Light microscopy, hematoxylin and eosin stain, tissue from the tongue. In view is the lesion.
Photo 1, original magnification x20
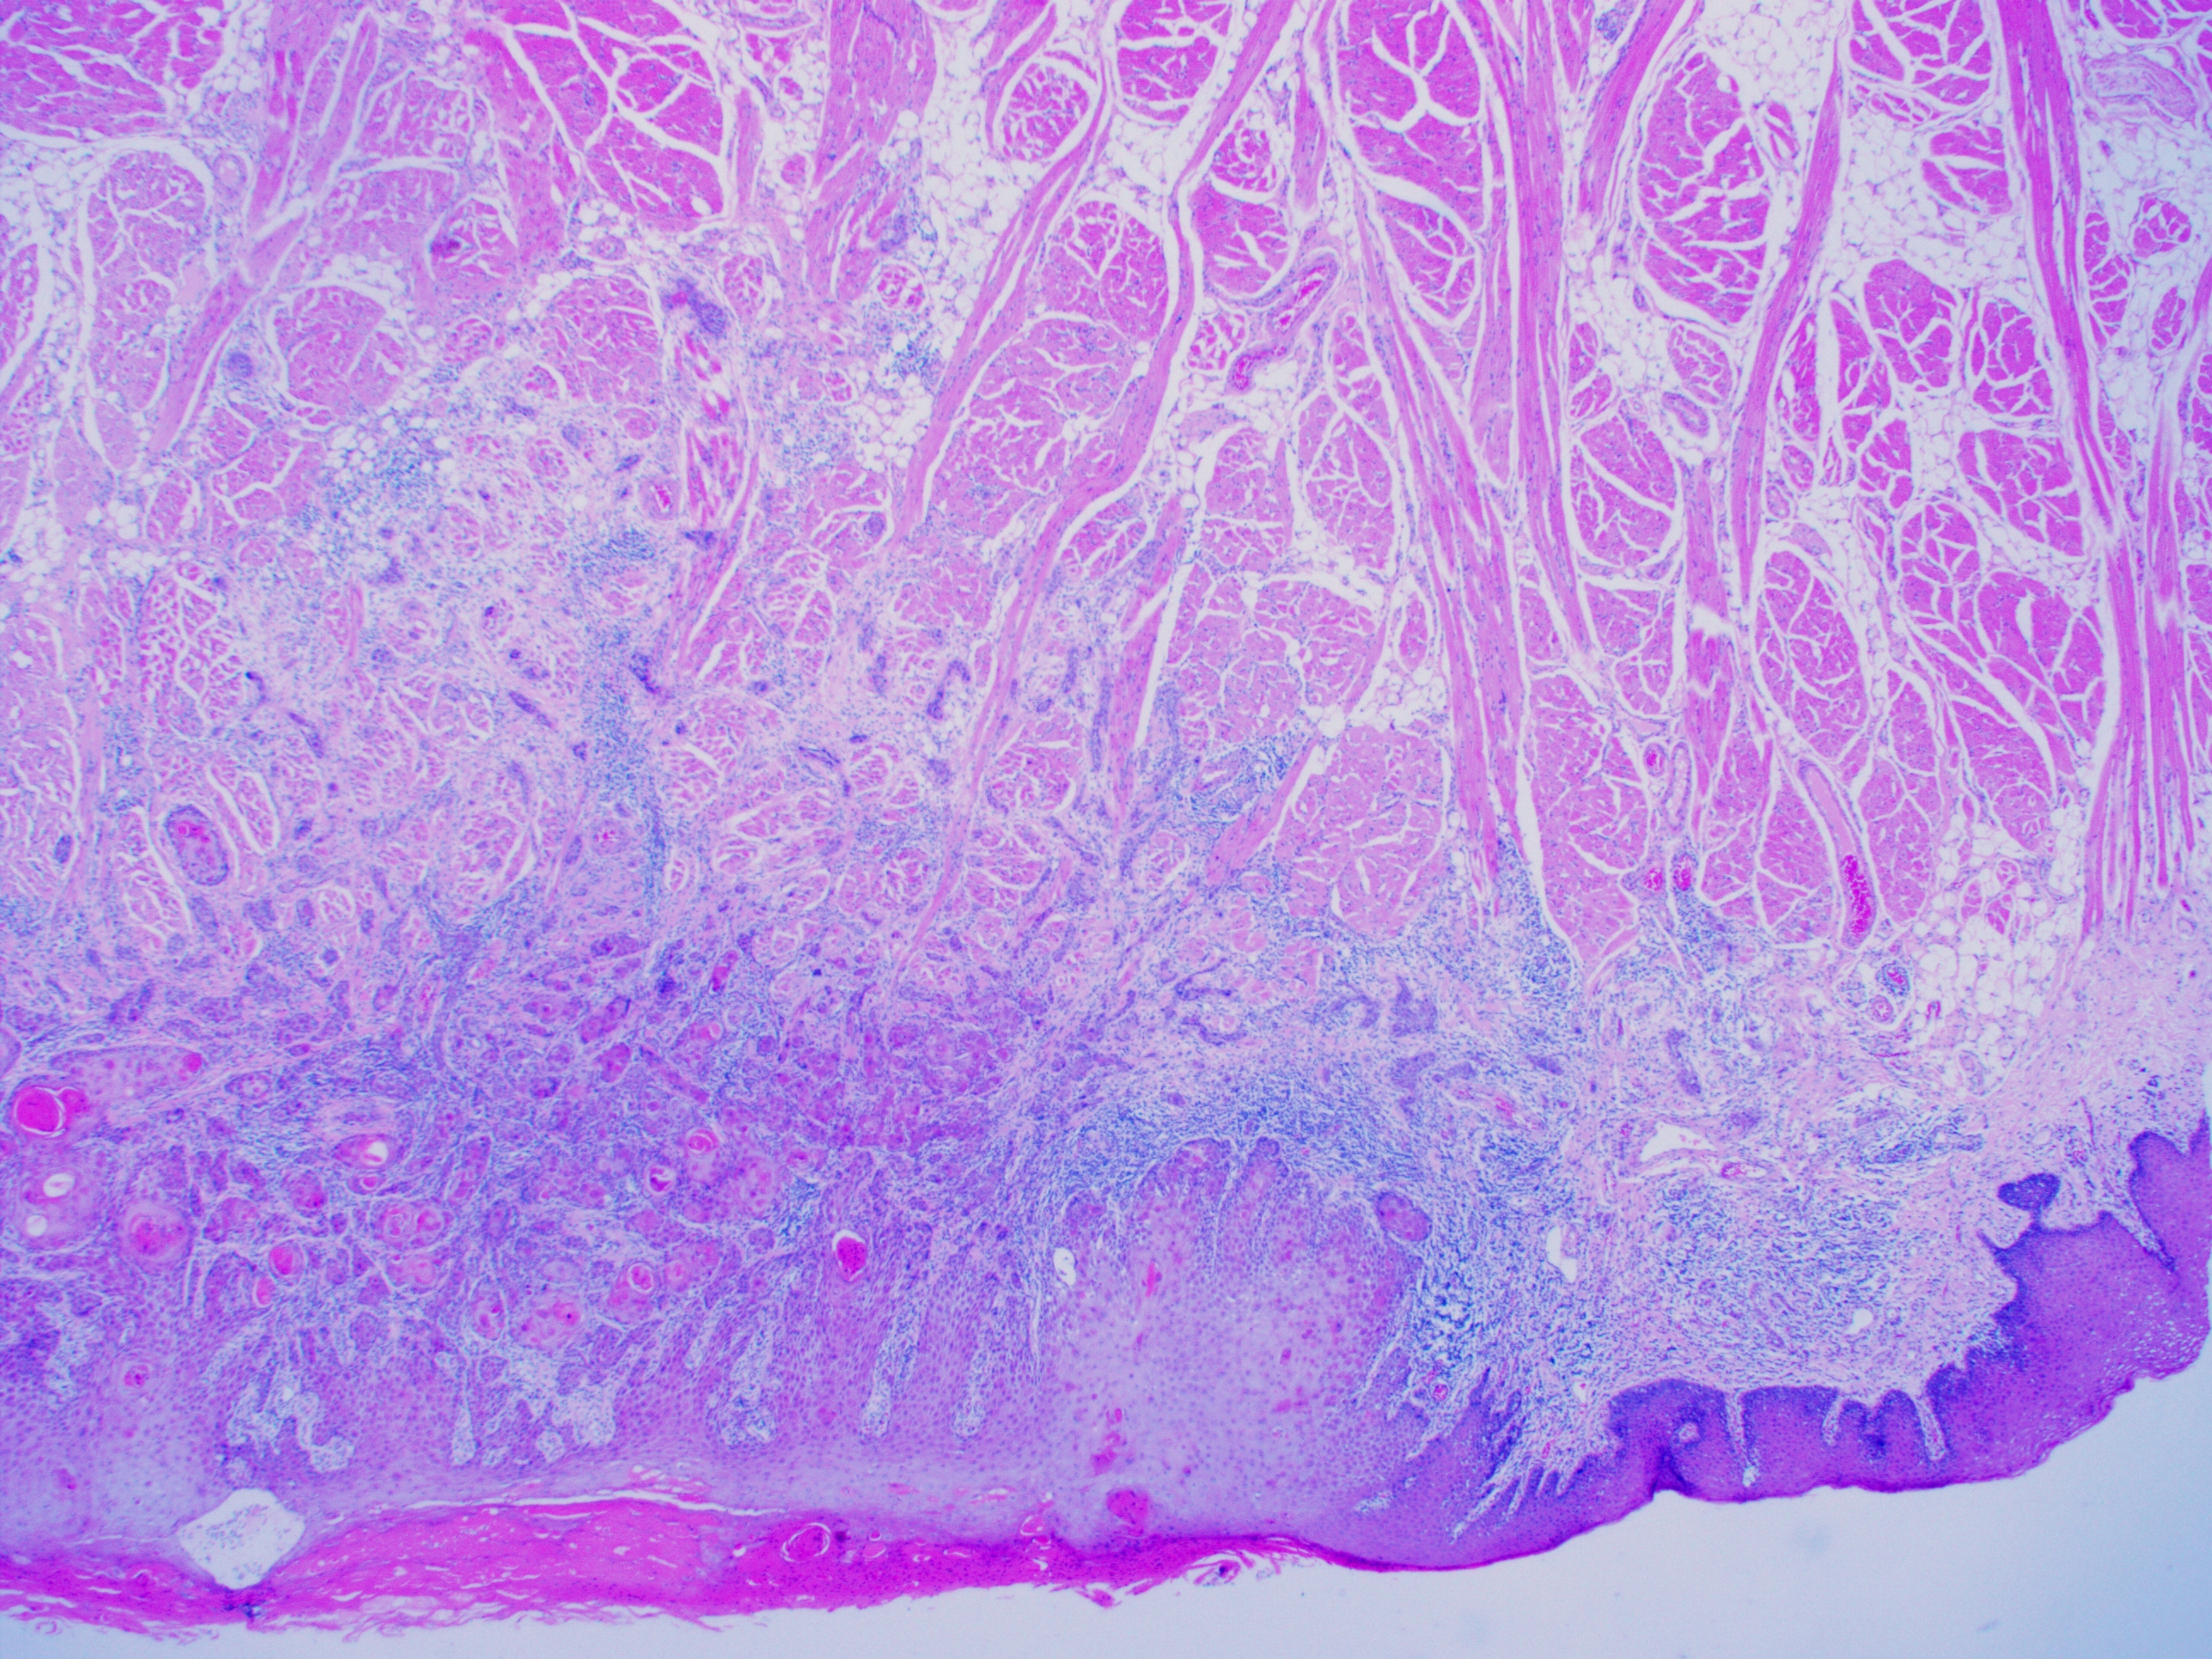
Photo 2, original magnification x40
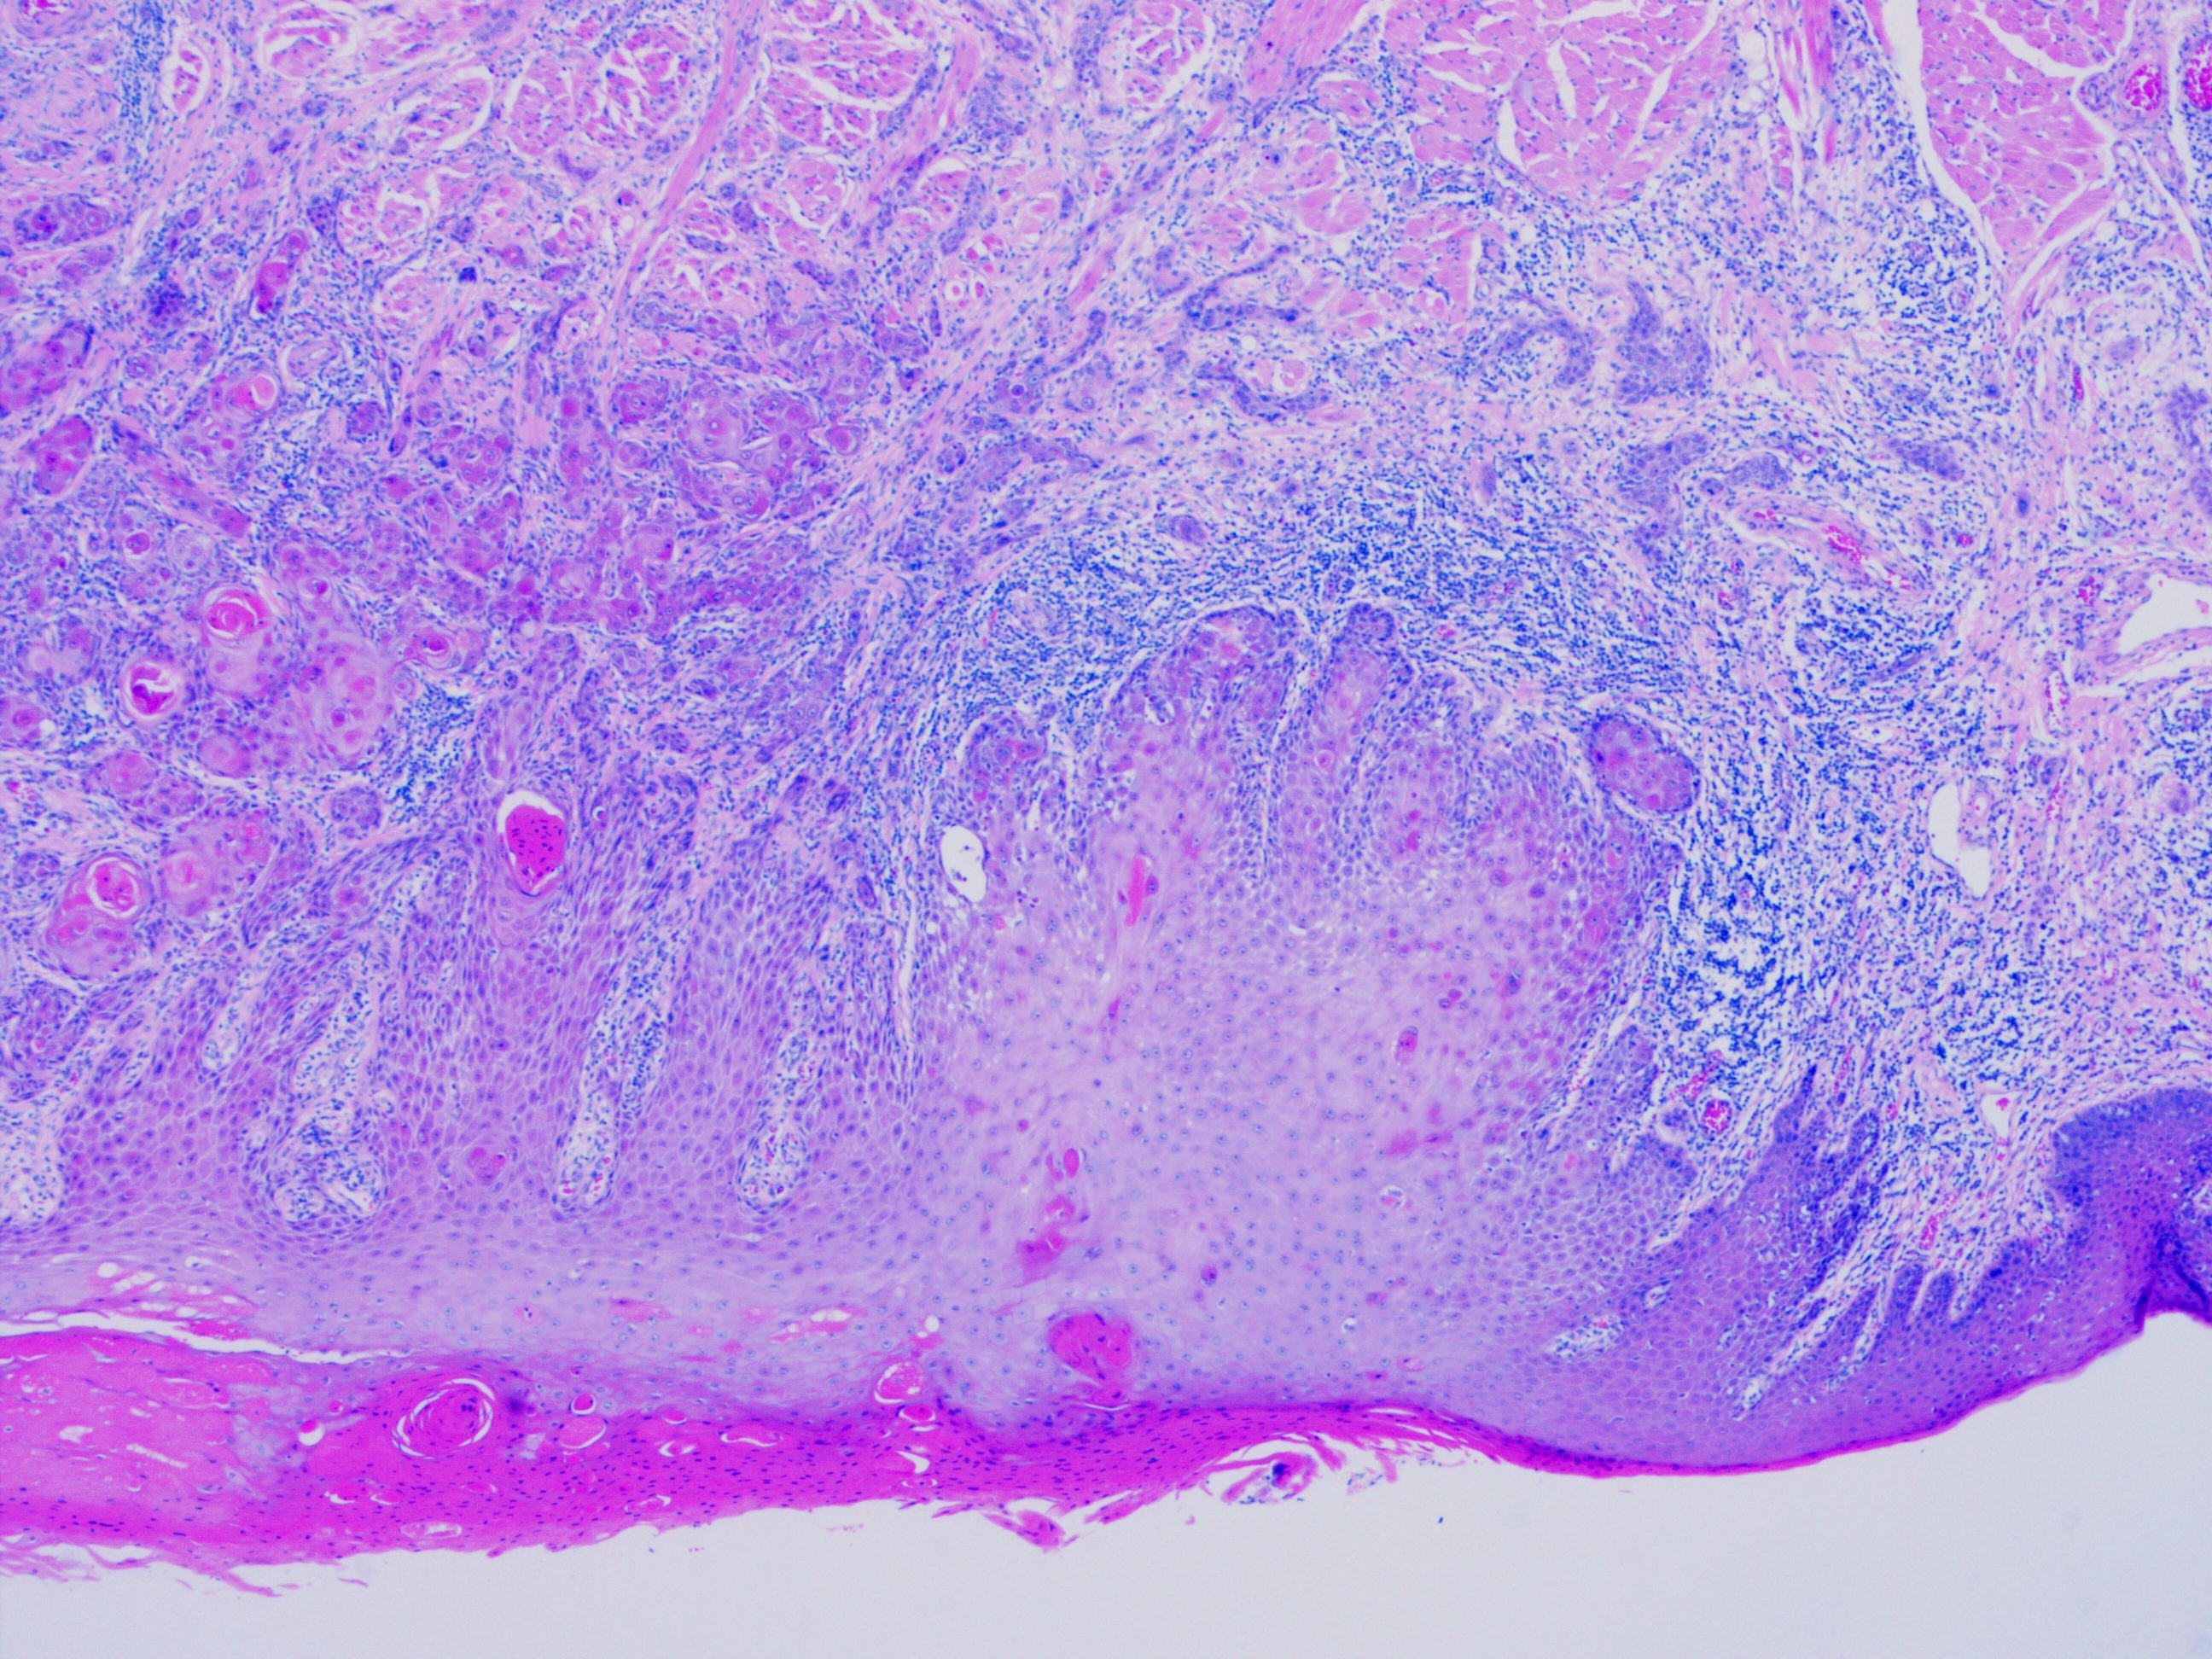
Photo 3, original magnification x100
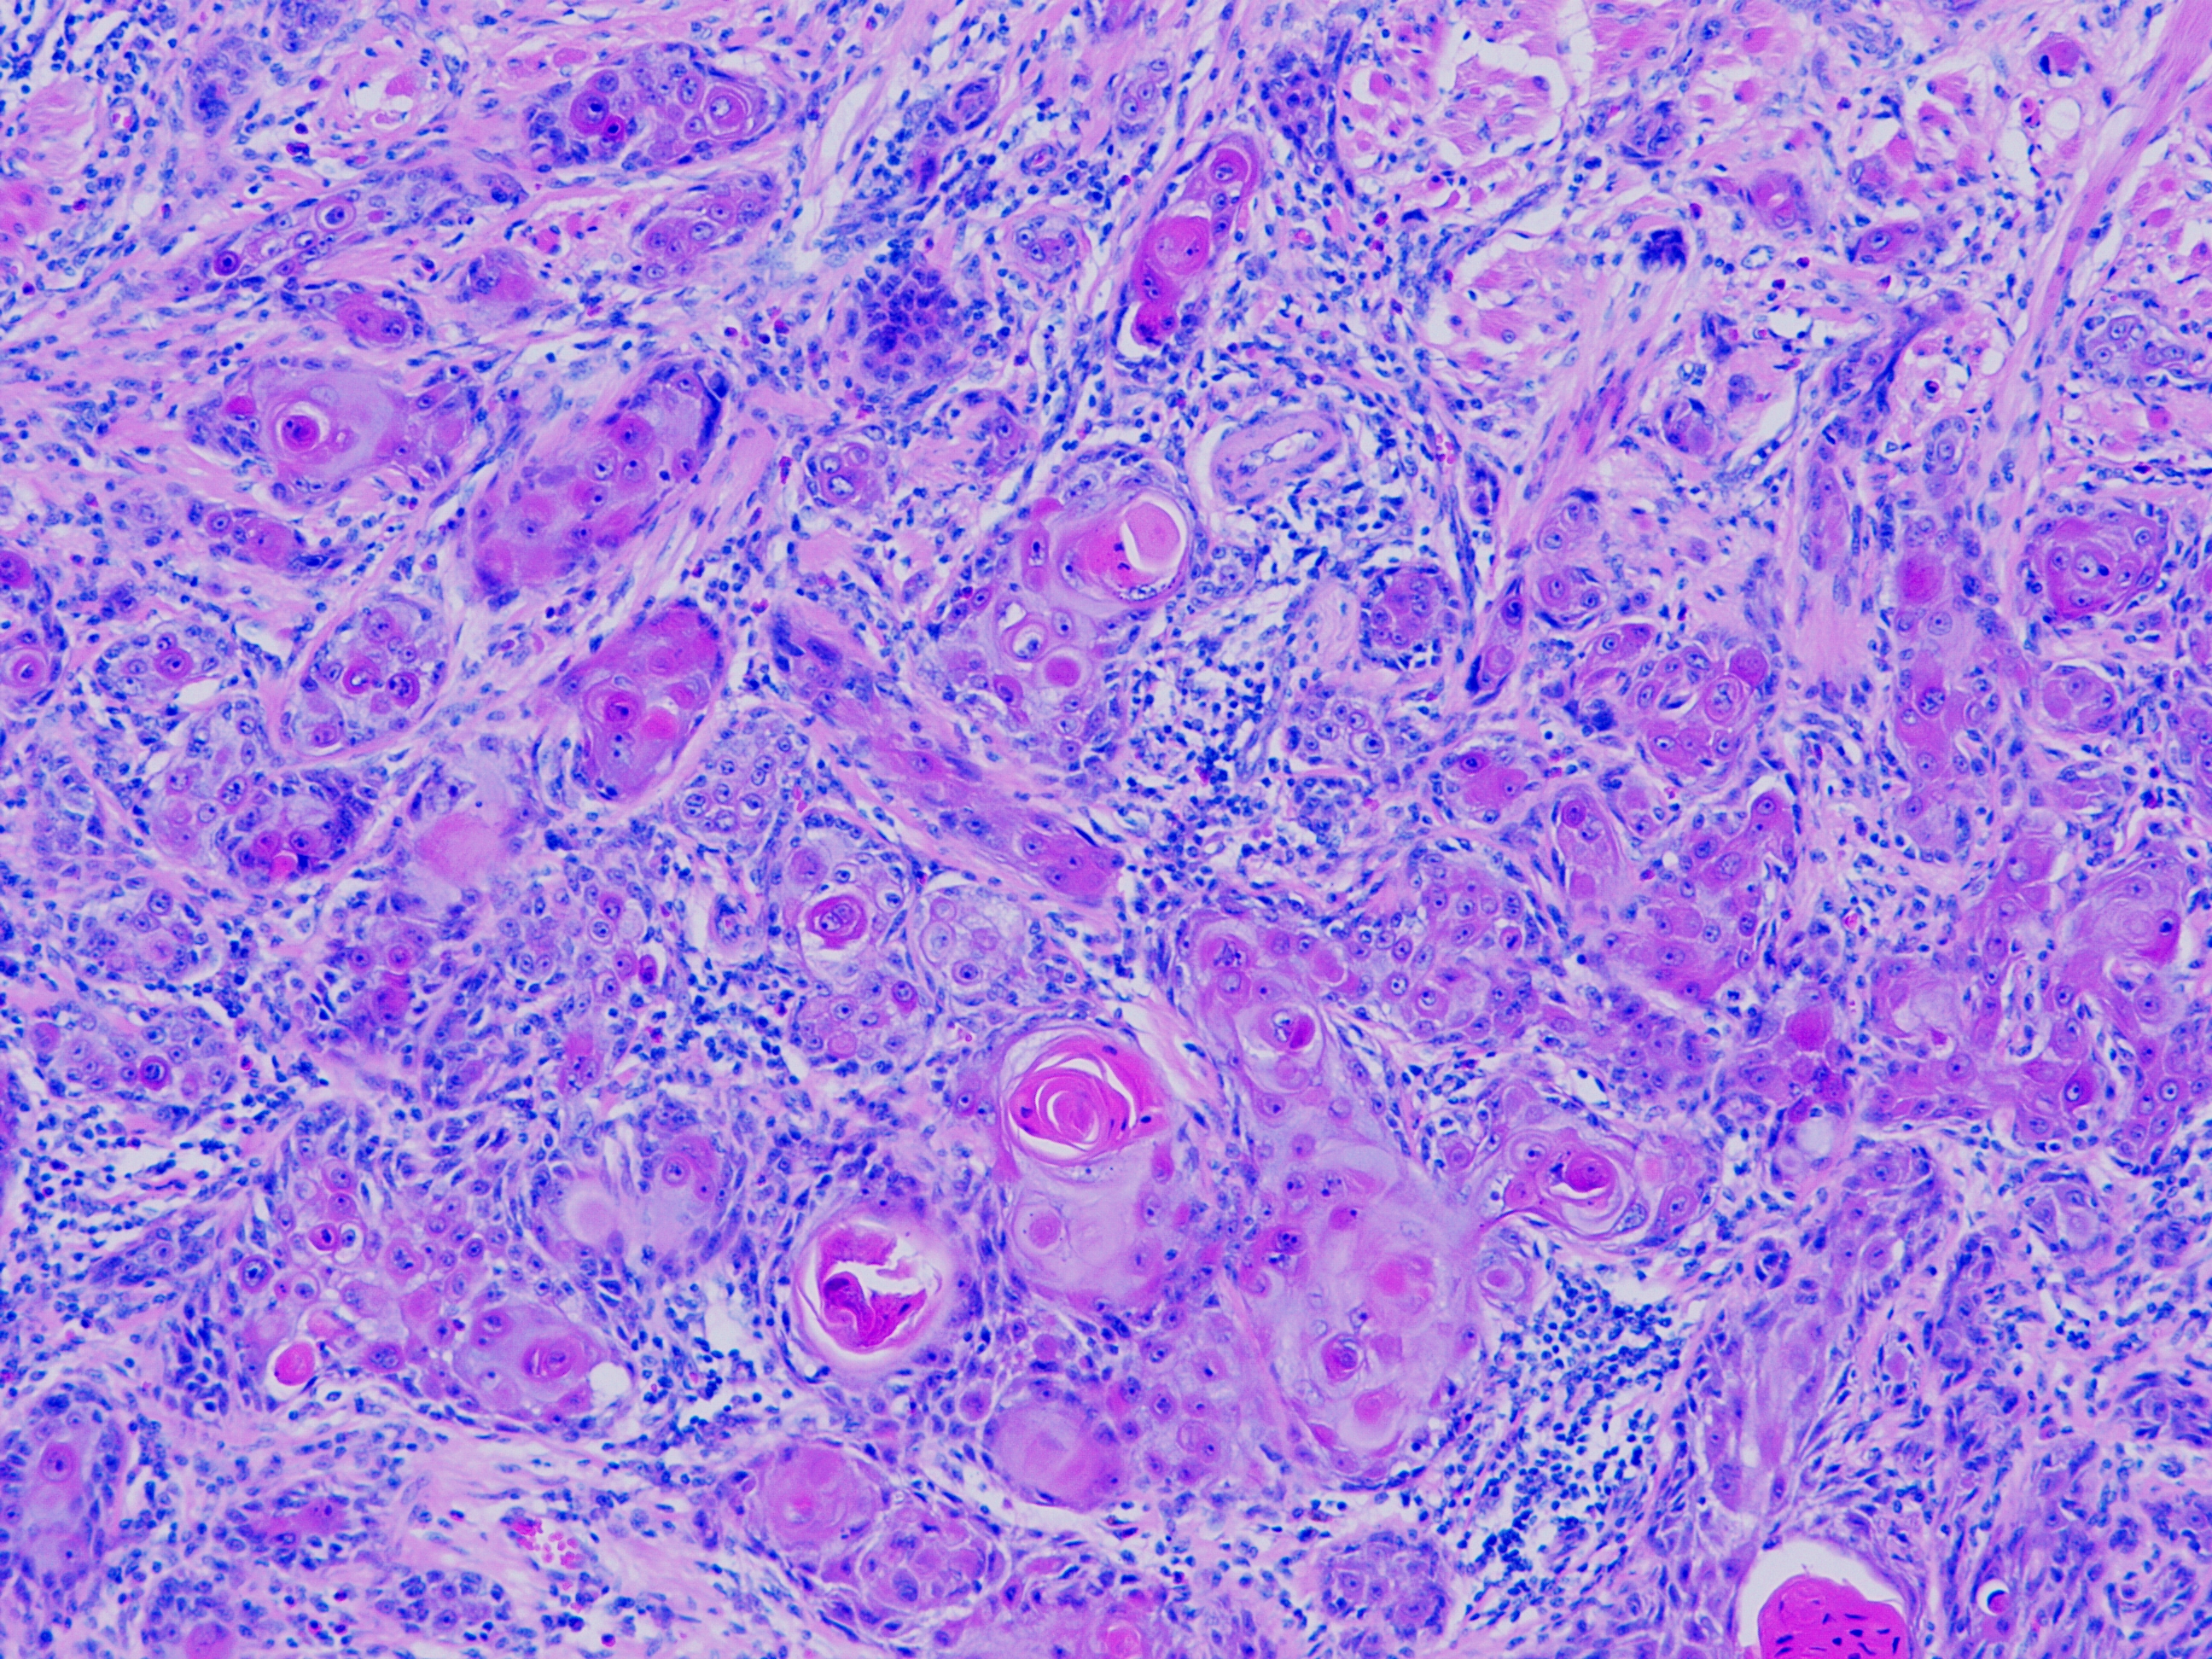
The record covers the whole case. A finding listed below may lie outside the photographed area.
Pathology gave a diagnosis of squamous cell carcinoma (SCC), moderately differentiated. There is no record of perineural invasion, intravascular tumor emboli or metastasis to head and neck lymph nodes. The surgical margin was recorded as negative.